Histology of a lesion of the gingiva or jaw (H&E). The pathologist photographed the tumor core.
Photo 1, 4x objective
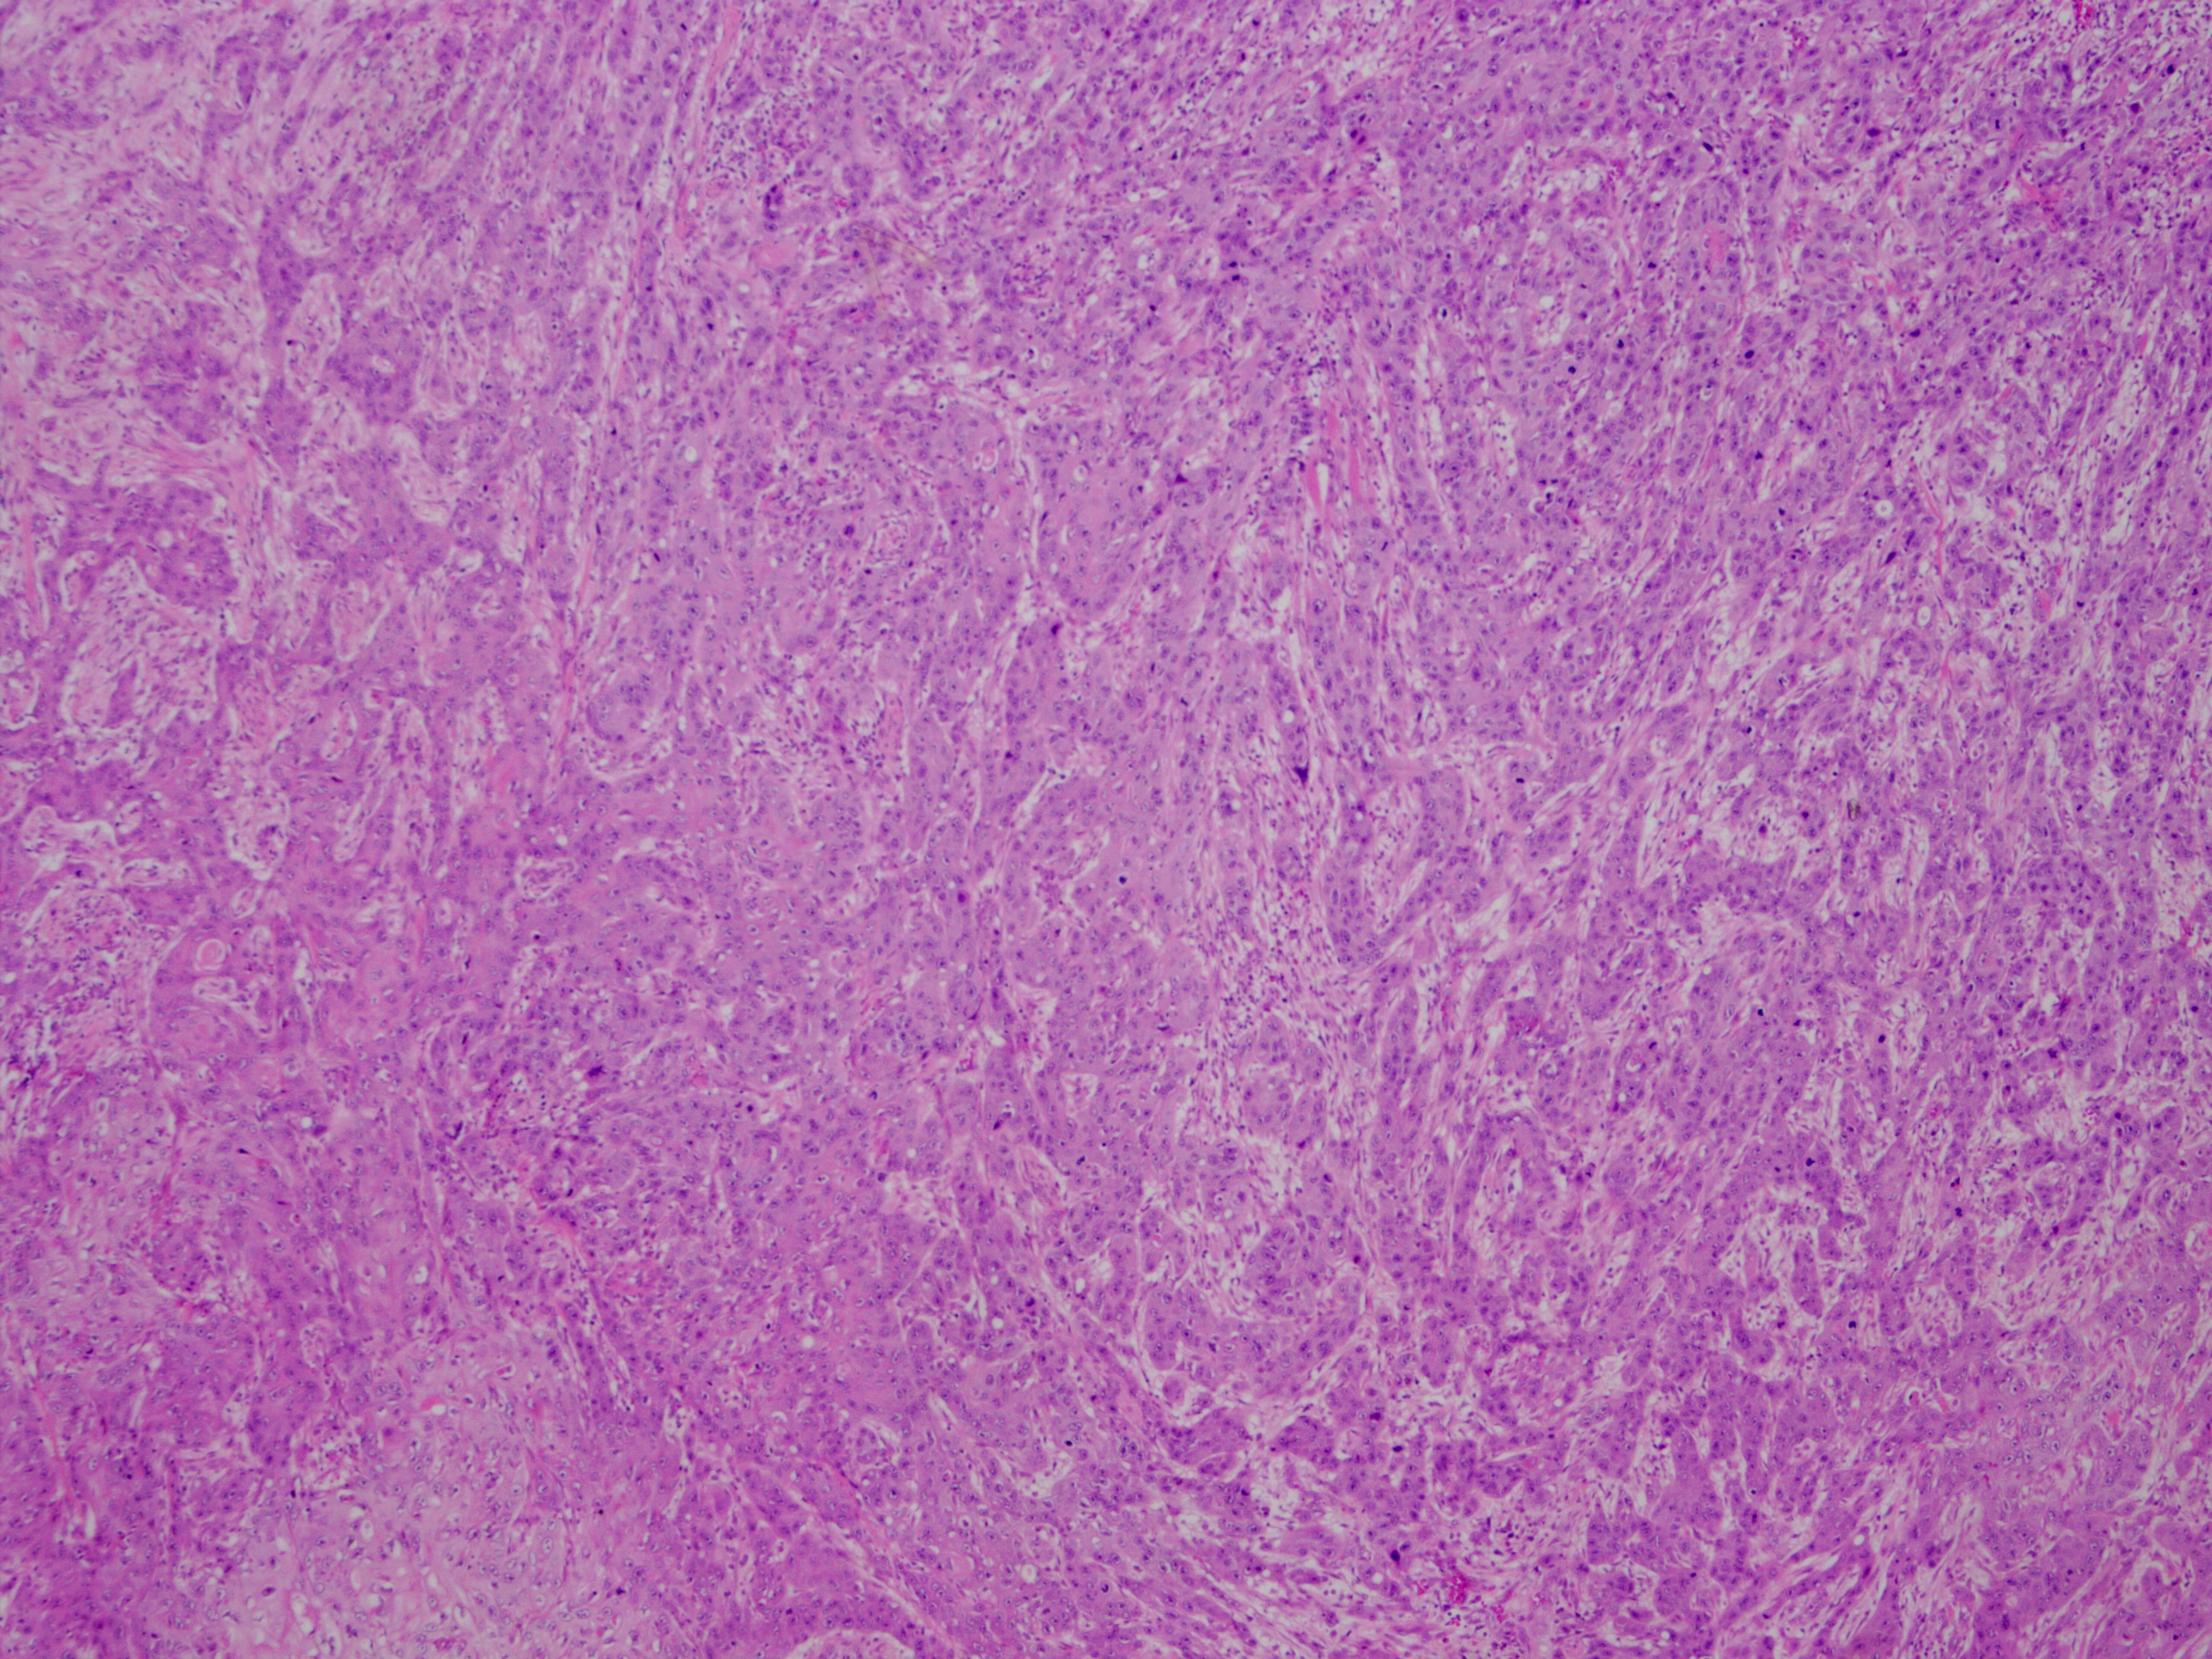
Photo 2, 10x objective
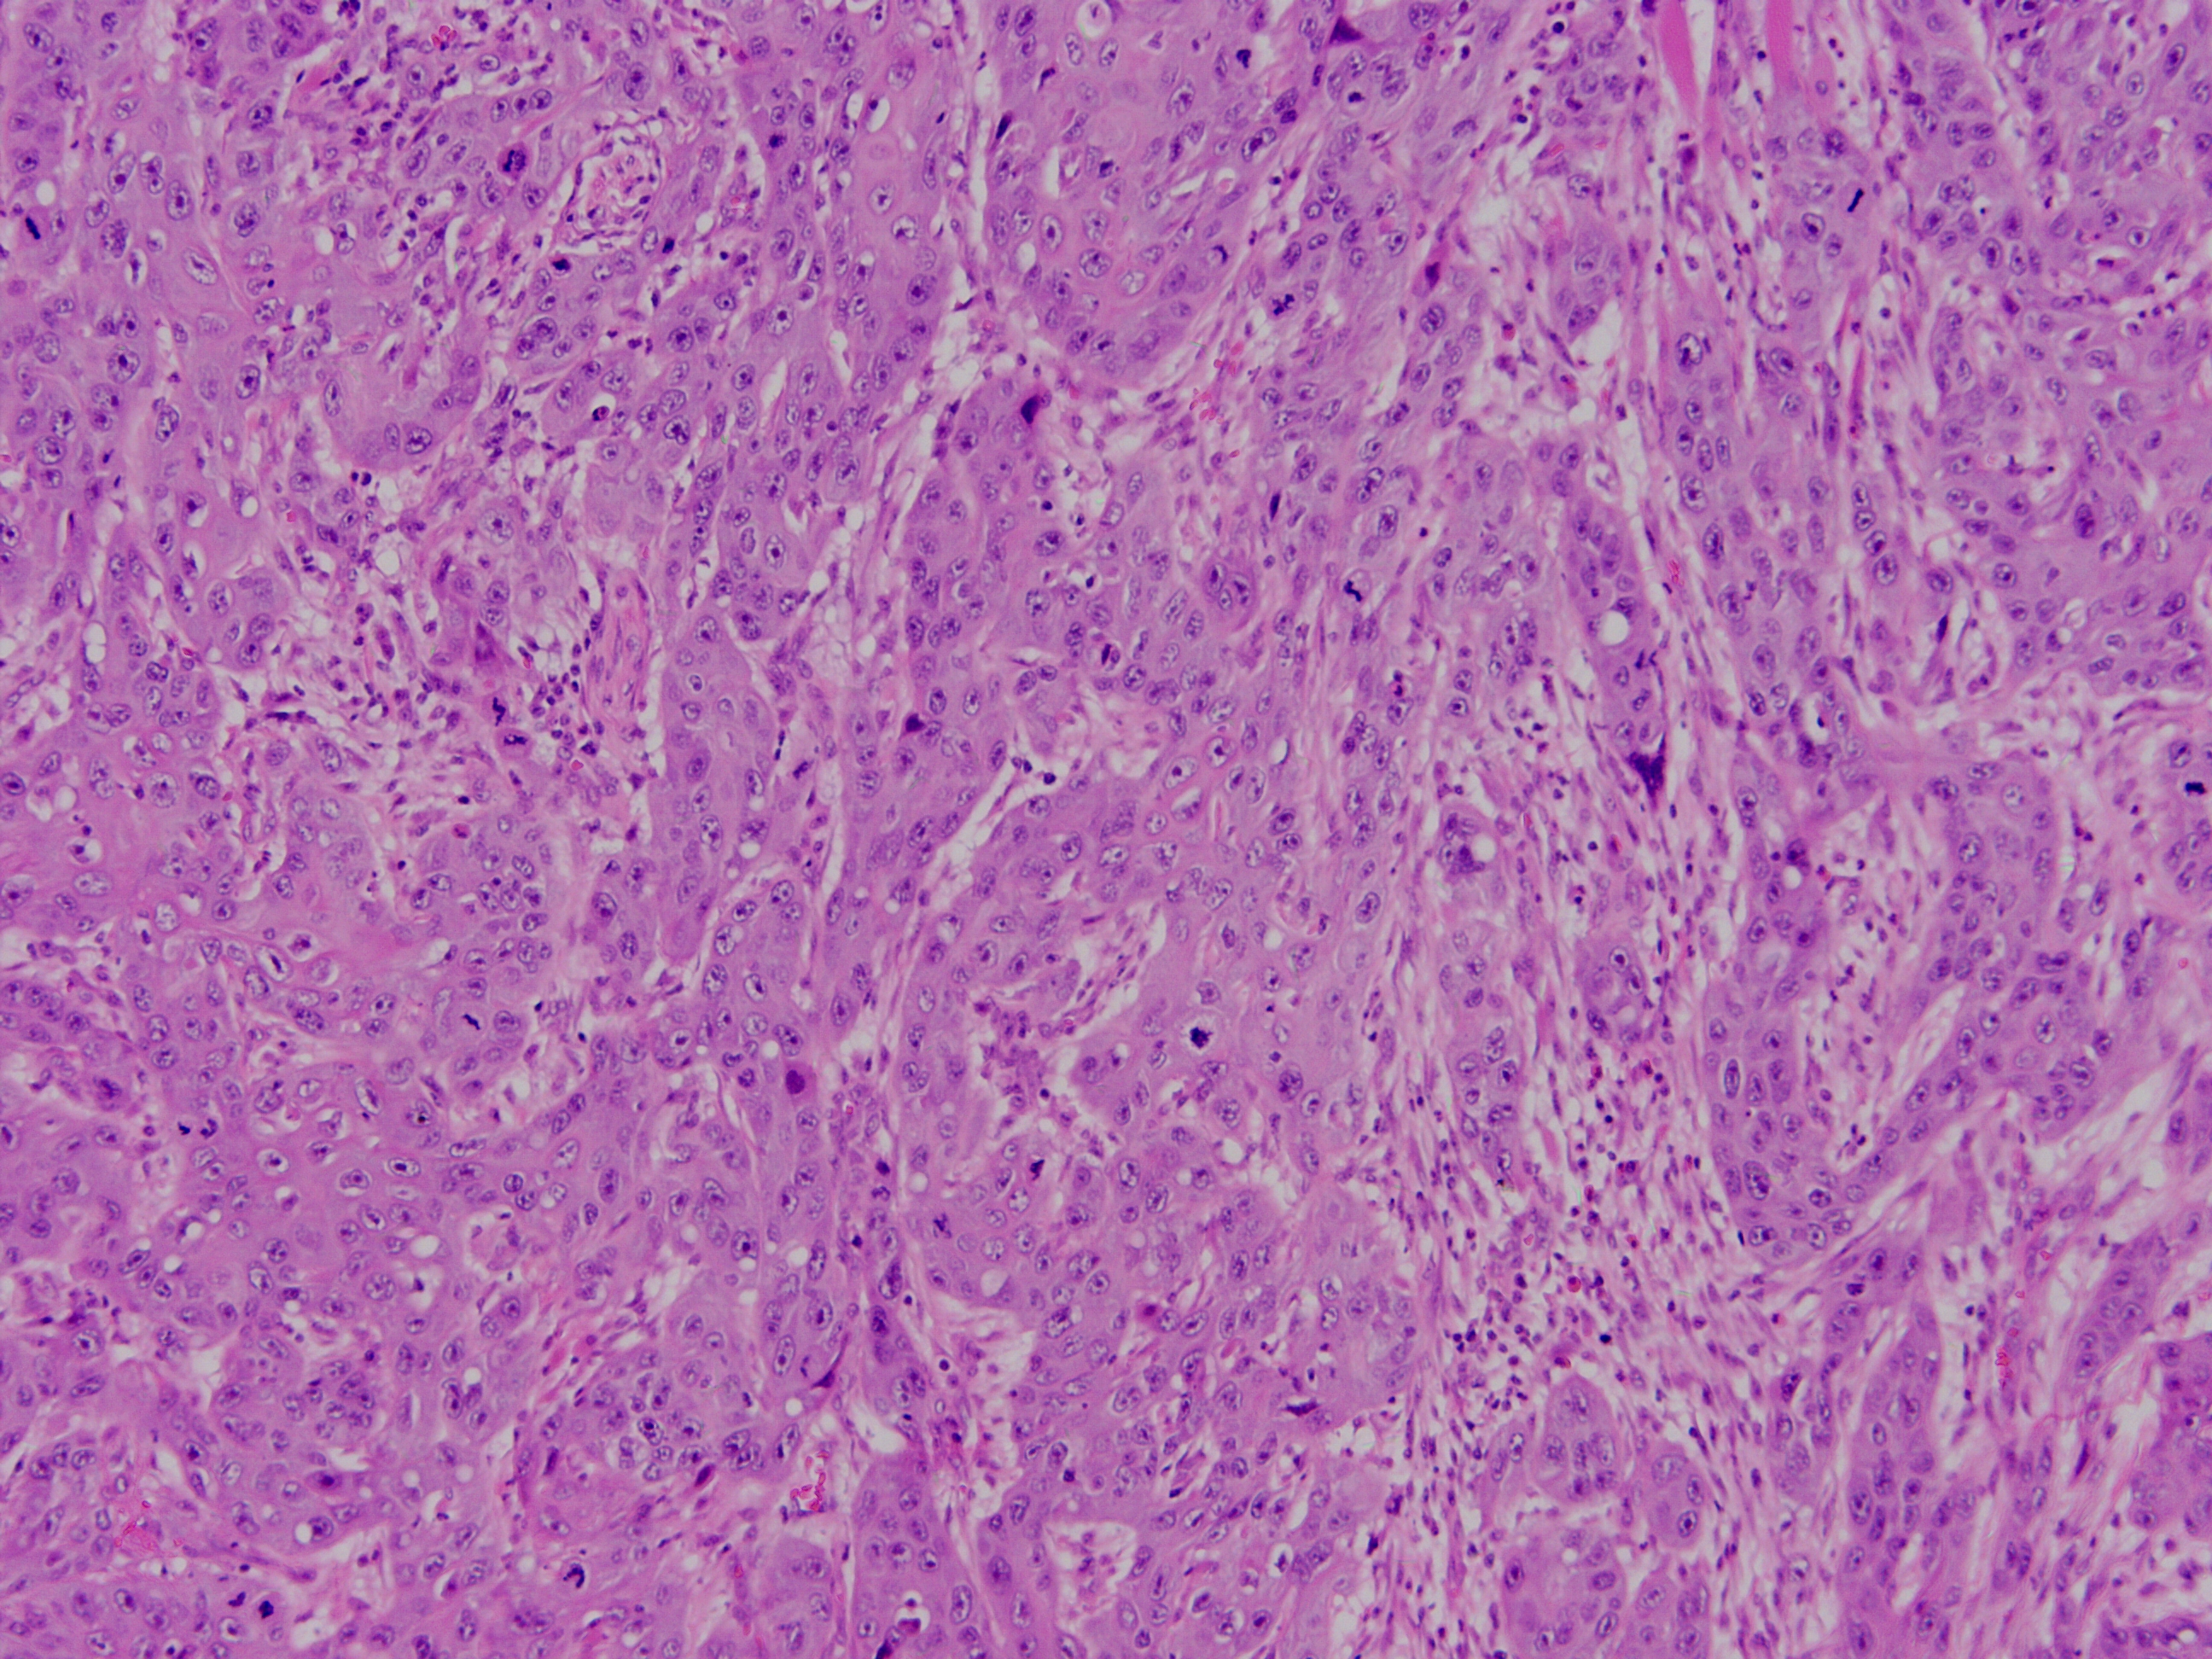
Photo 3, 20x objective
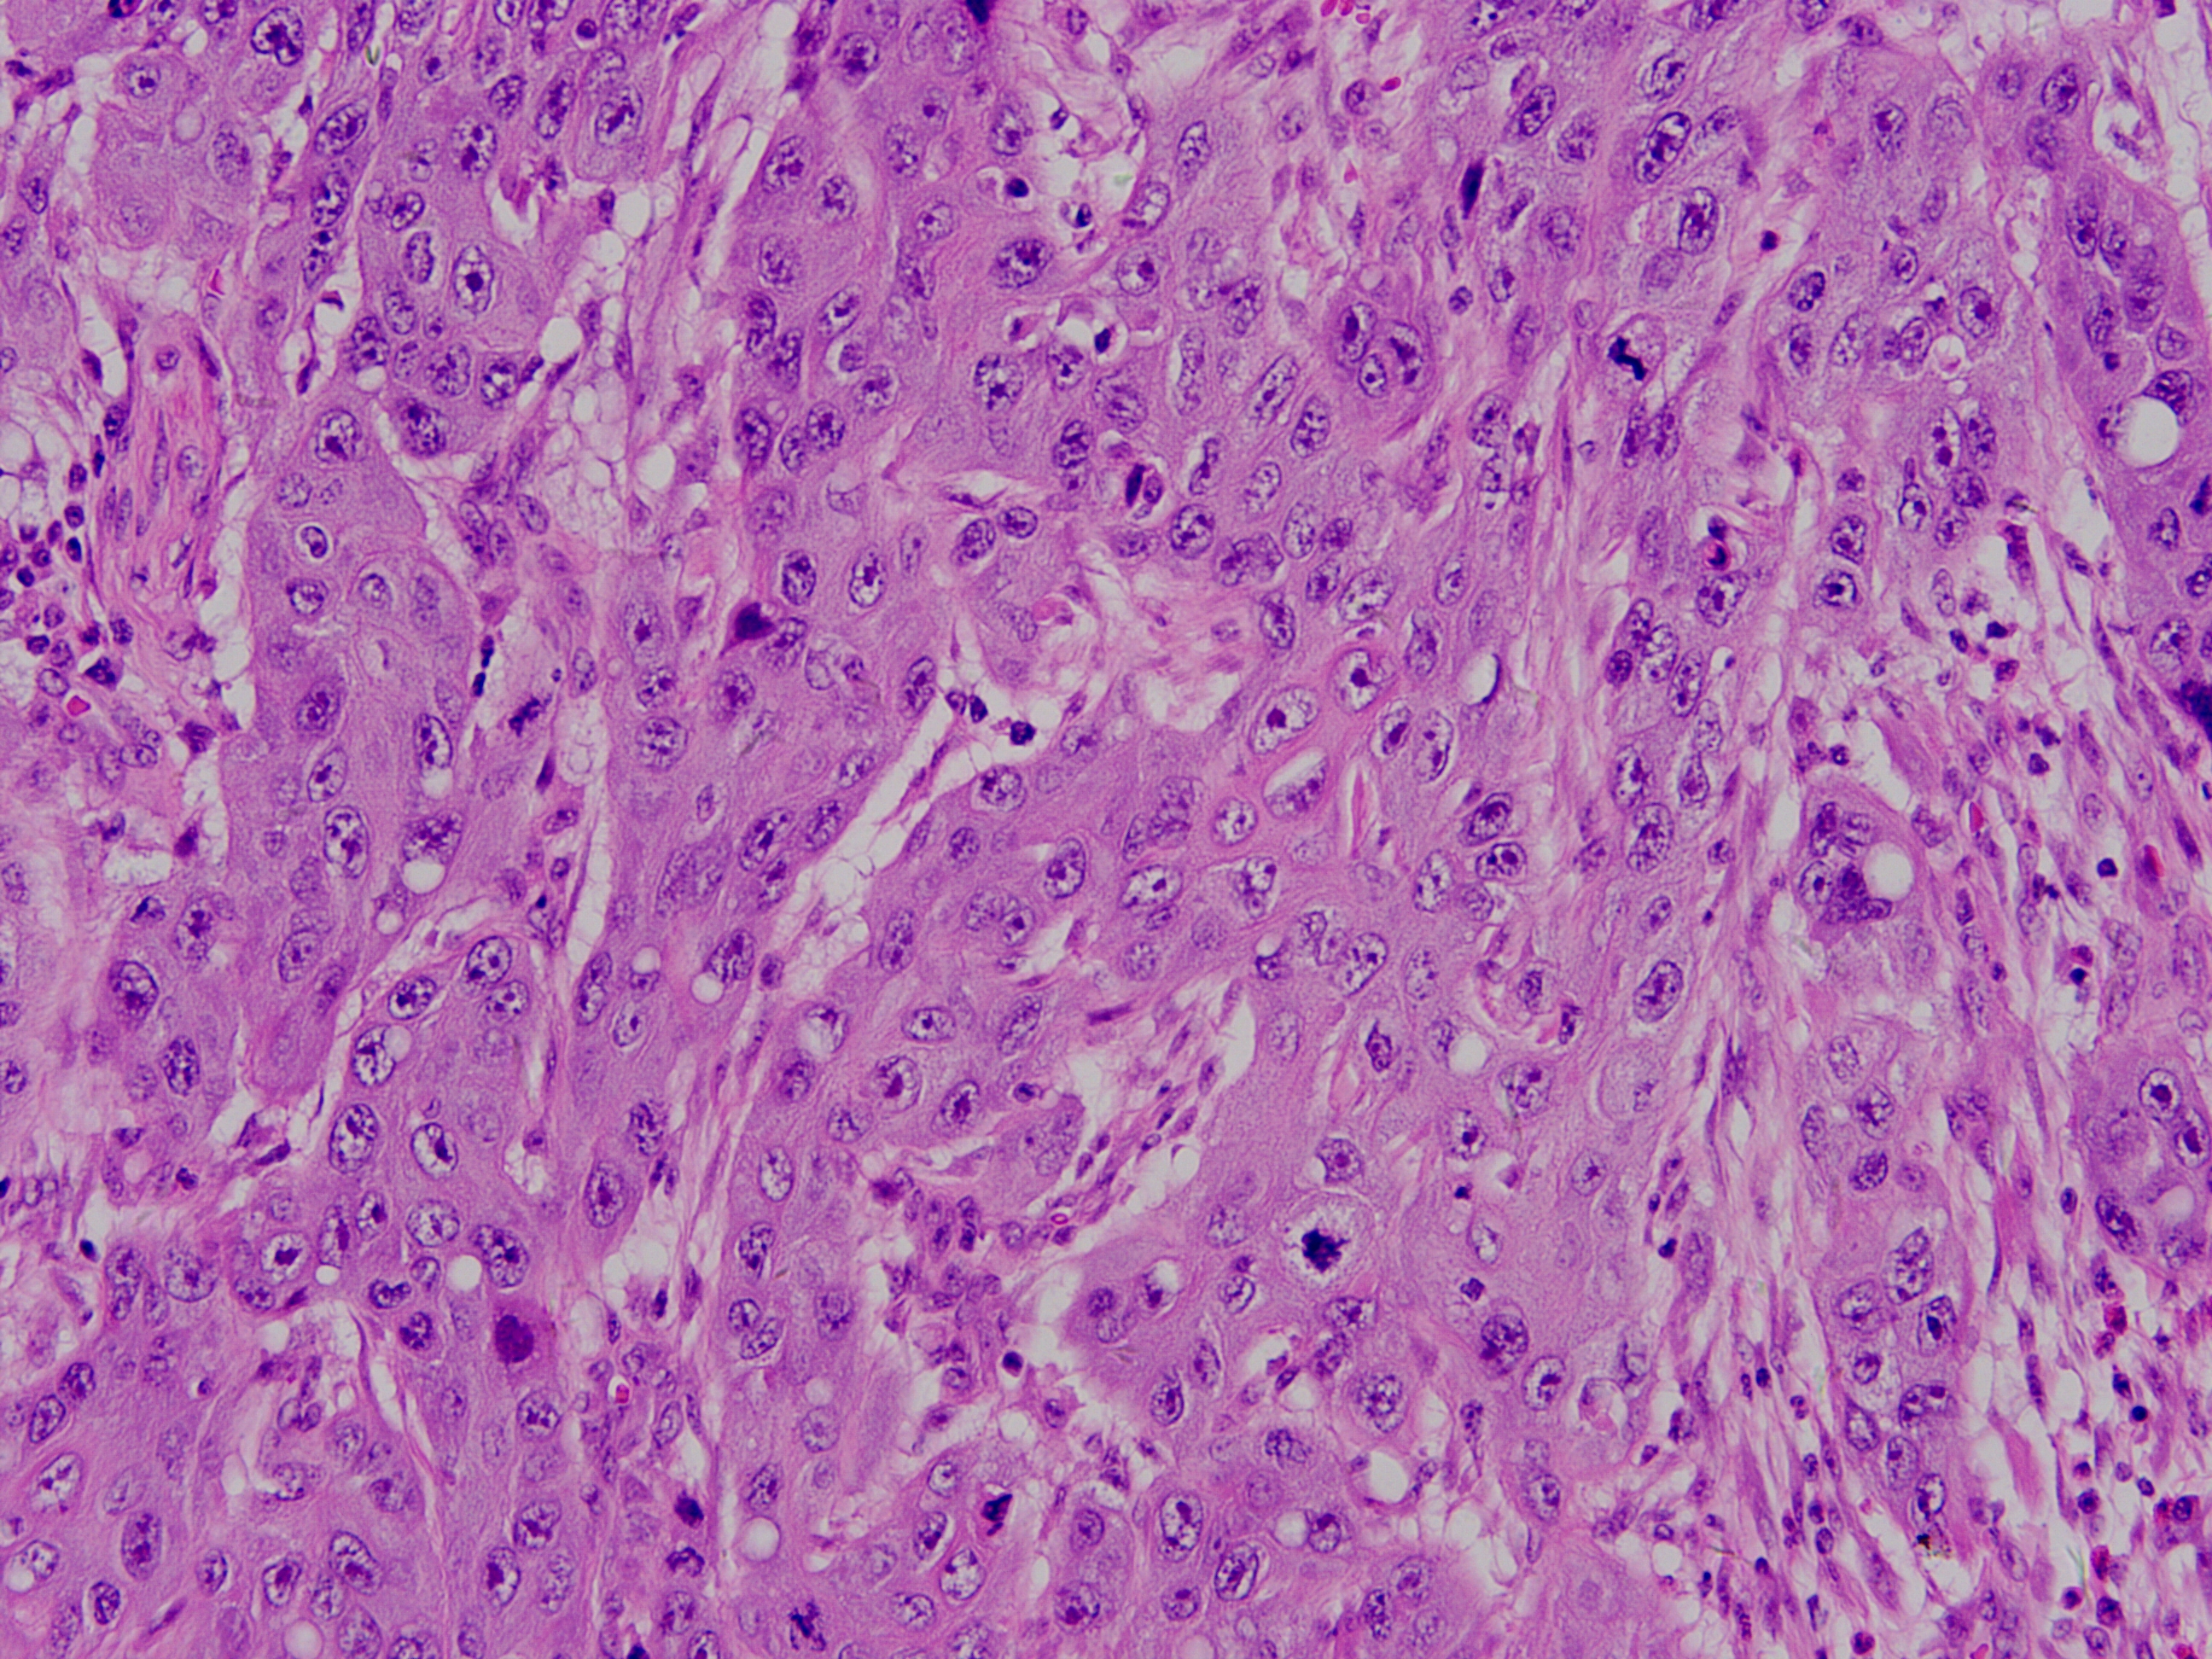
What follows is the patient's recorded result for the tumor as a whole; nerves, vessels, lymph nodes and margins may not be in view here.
The diagnosis is moderately differentiated squamous cell carcinoma of the gingiva or jaw. The record notes lymph node metastasis. The record shows no perineural invasion or intravascular tumor emboli. The resection margin was negative.